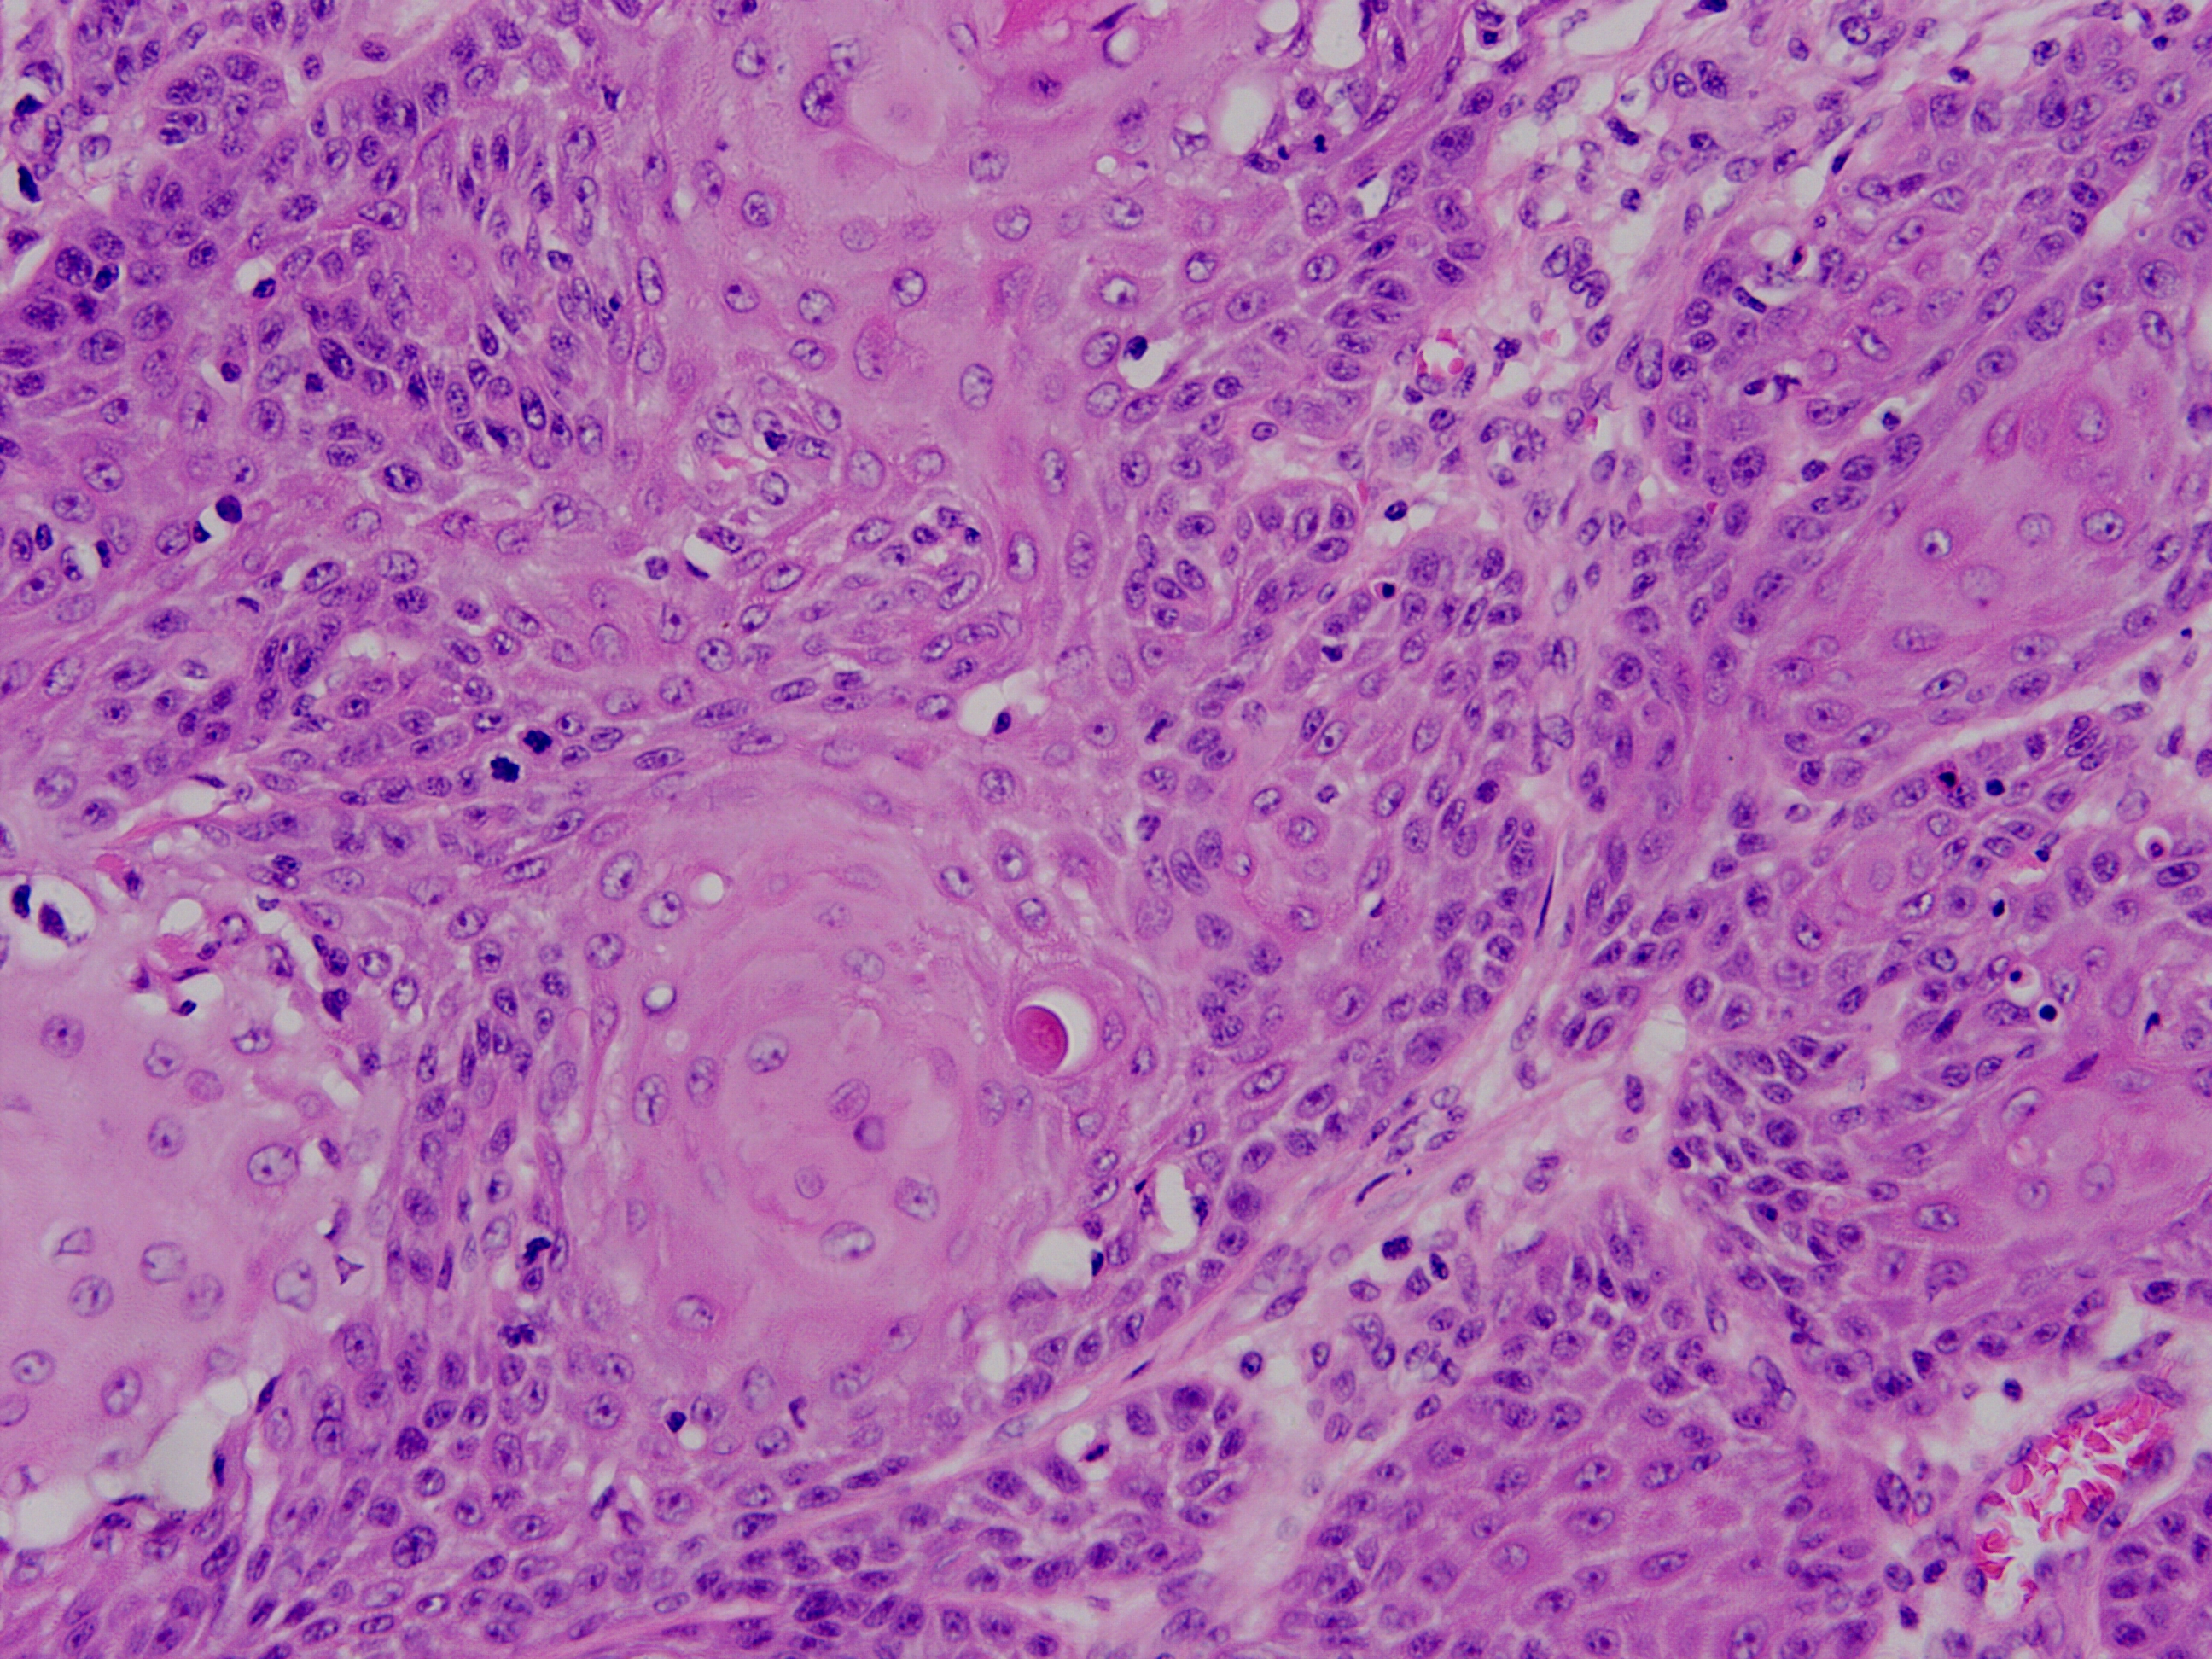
Above: 20× objective.
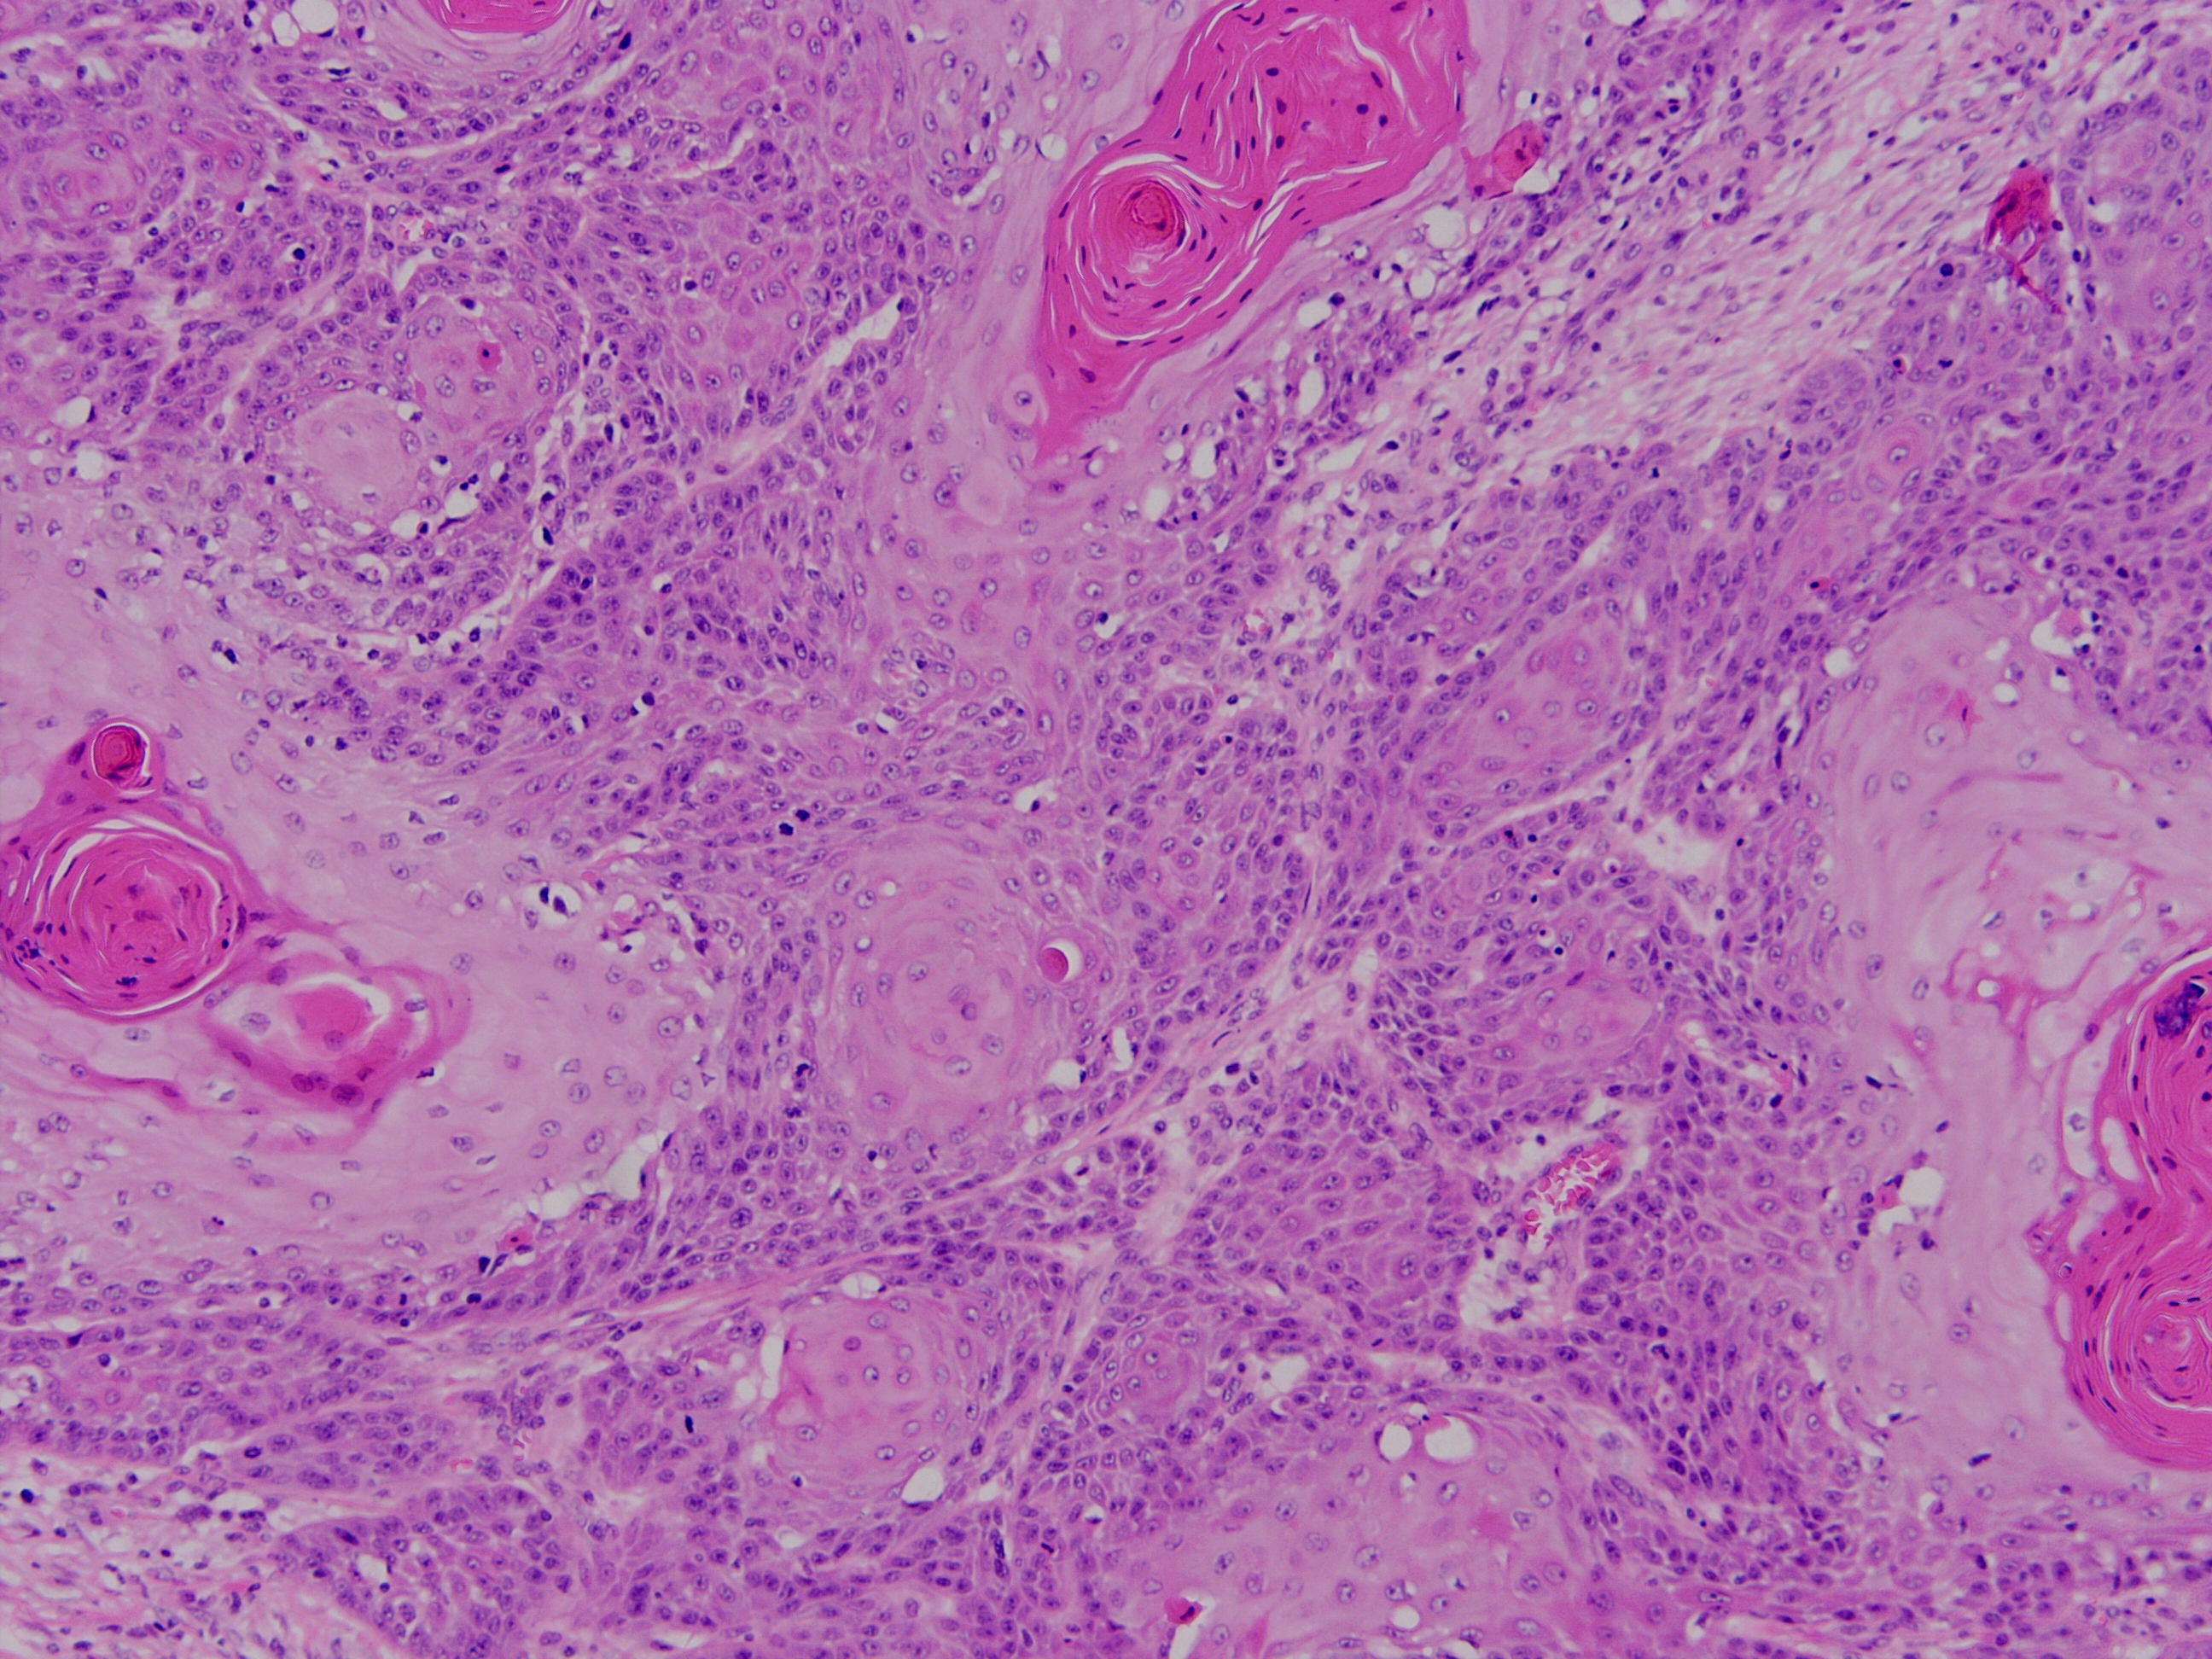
Above: 10× objective.
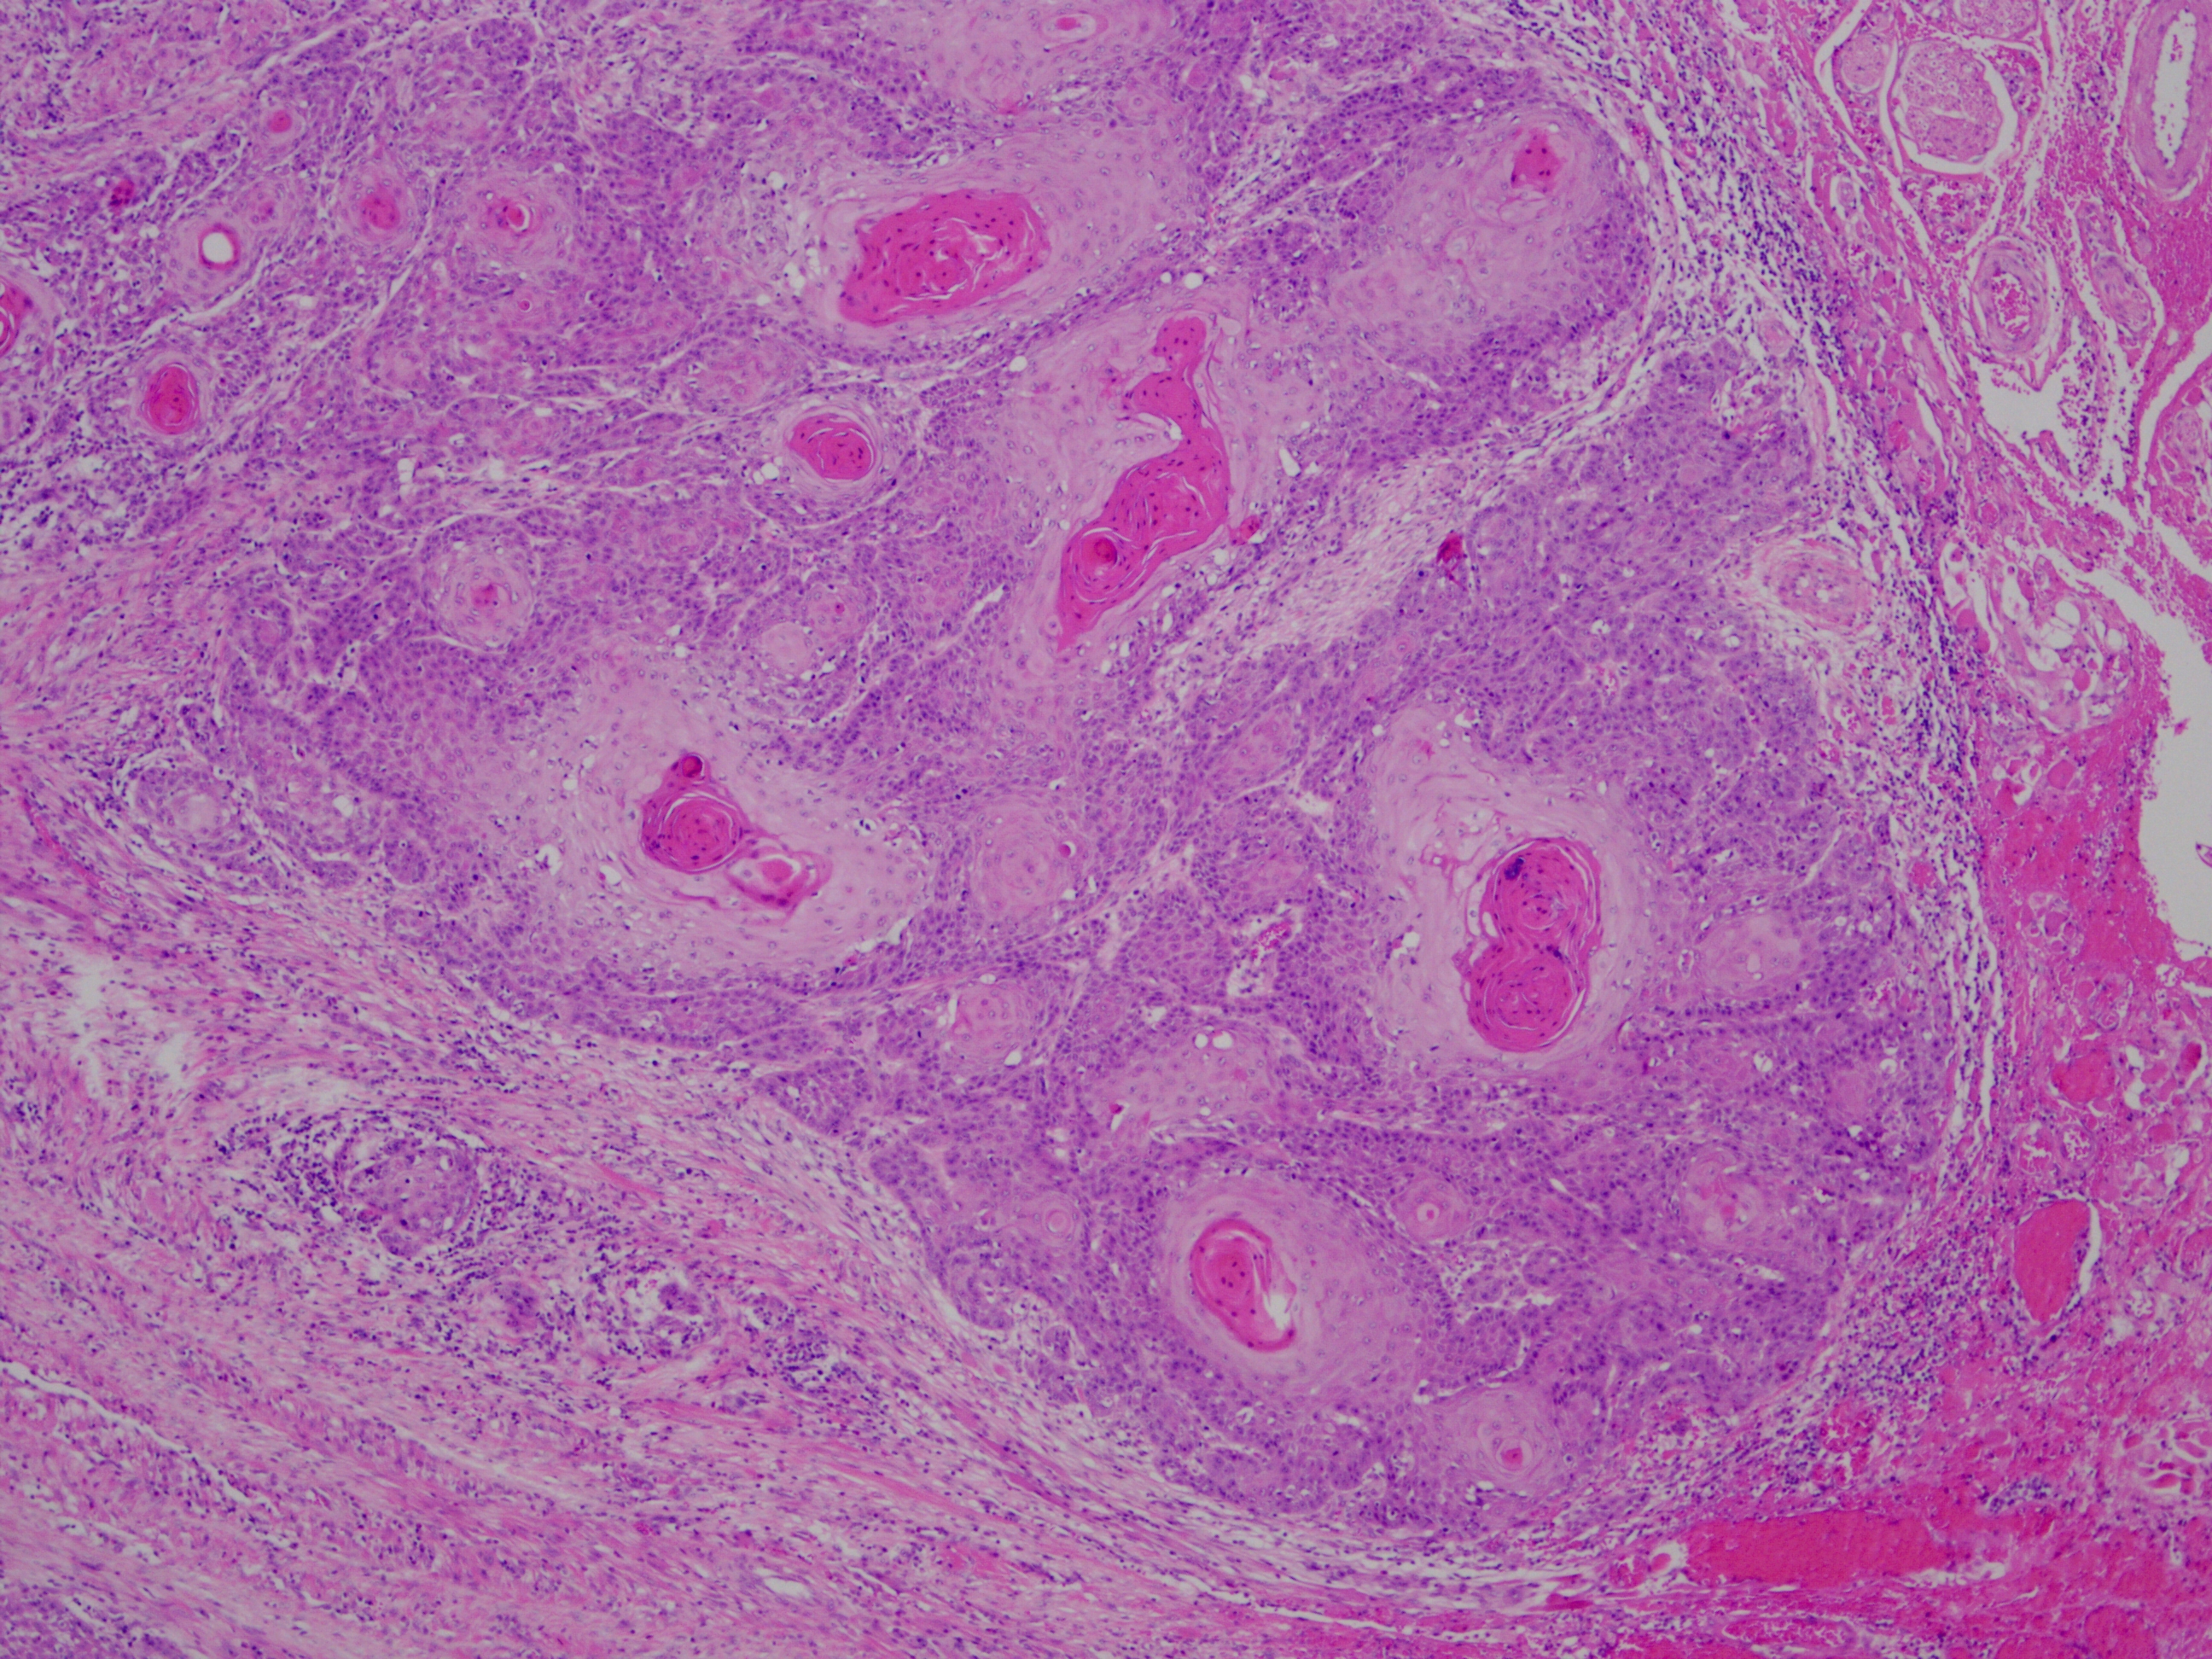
Above: 4× objective.
Light microscopy, hematoxylin and eosin stain, tissue from the gingiva or jaw. In view is the central part of the tumor.
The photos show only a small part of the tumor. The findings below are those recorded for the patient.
The tumor was diagnosed as oral squamous cell carcinoma, moderately differentiated. The record does not list vascular invasion, perineural invasion or metastasis to head and neck lymph nodes. The resection margin was recorded as negative.